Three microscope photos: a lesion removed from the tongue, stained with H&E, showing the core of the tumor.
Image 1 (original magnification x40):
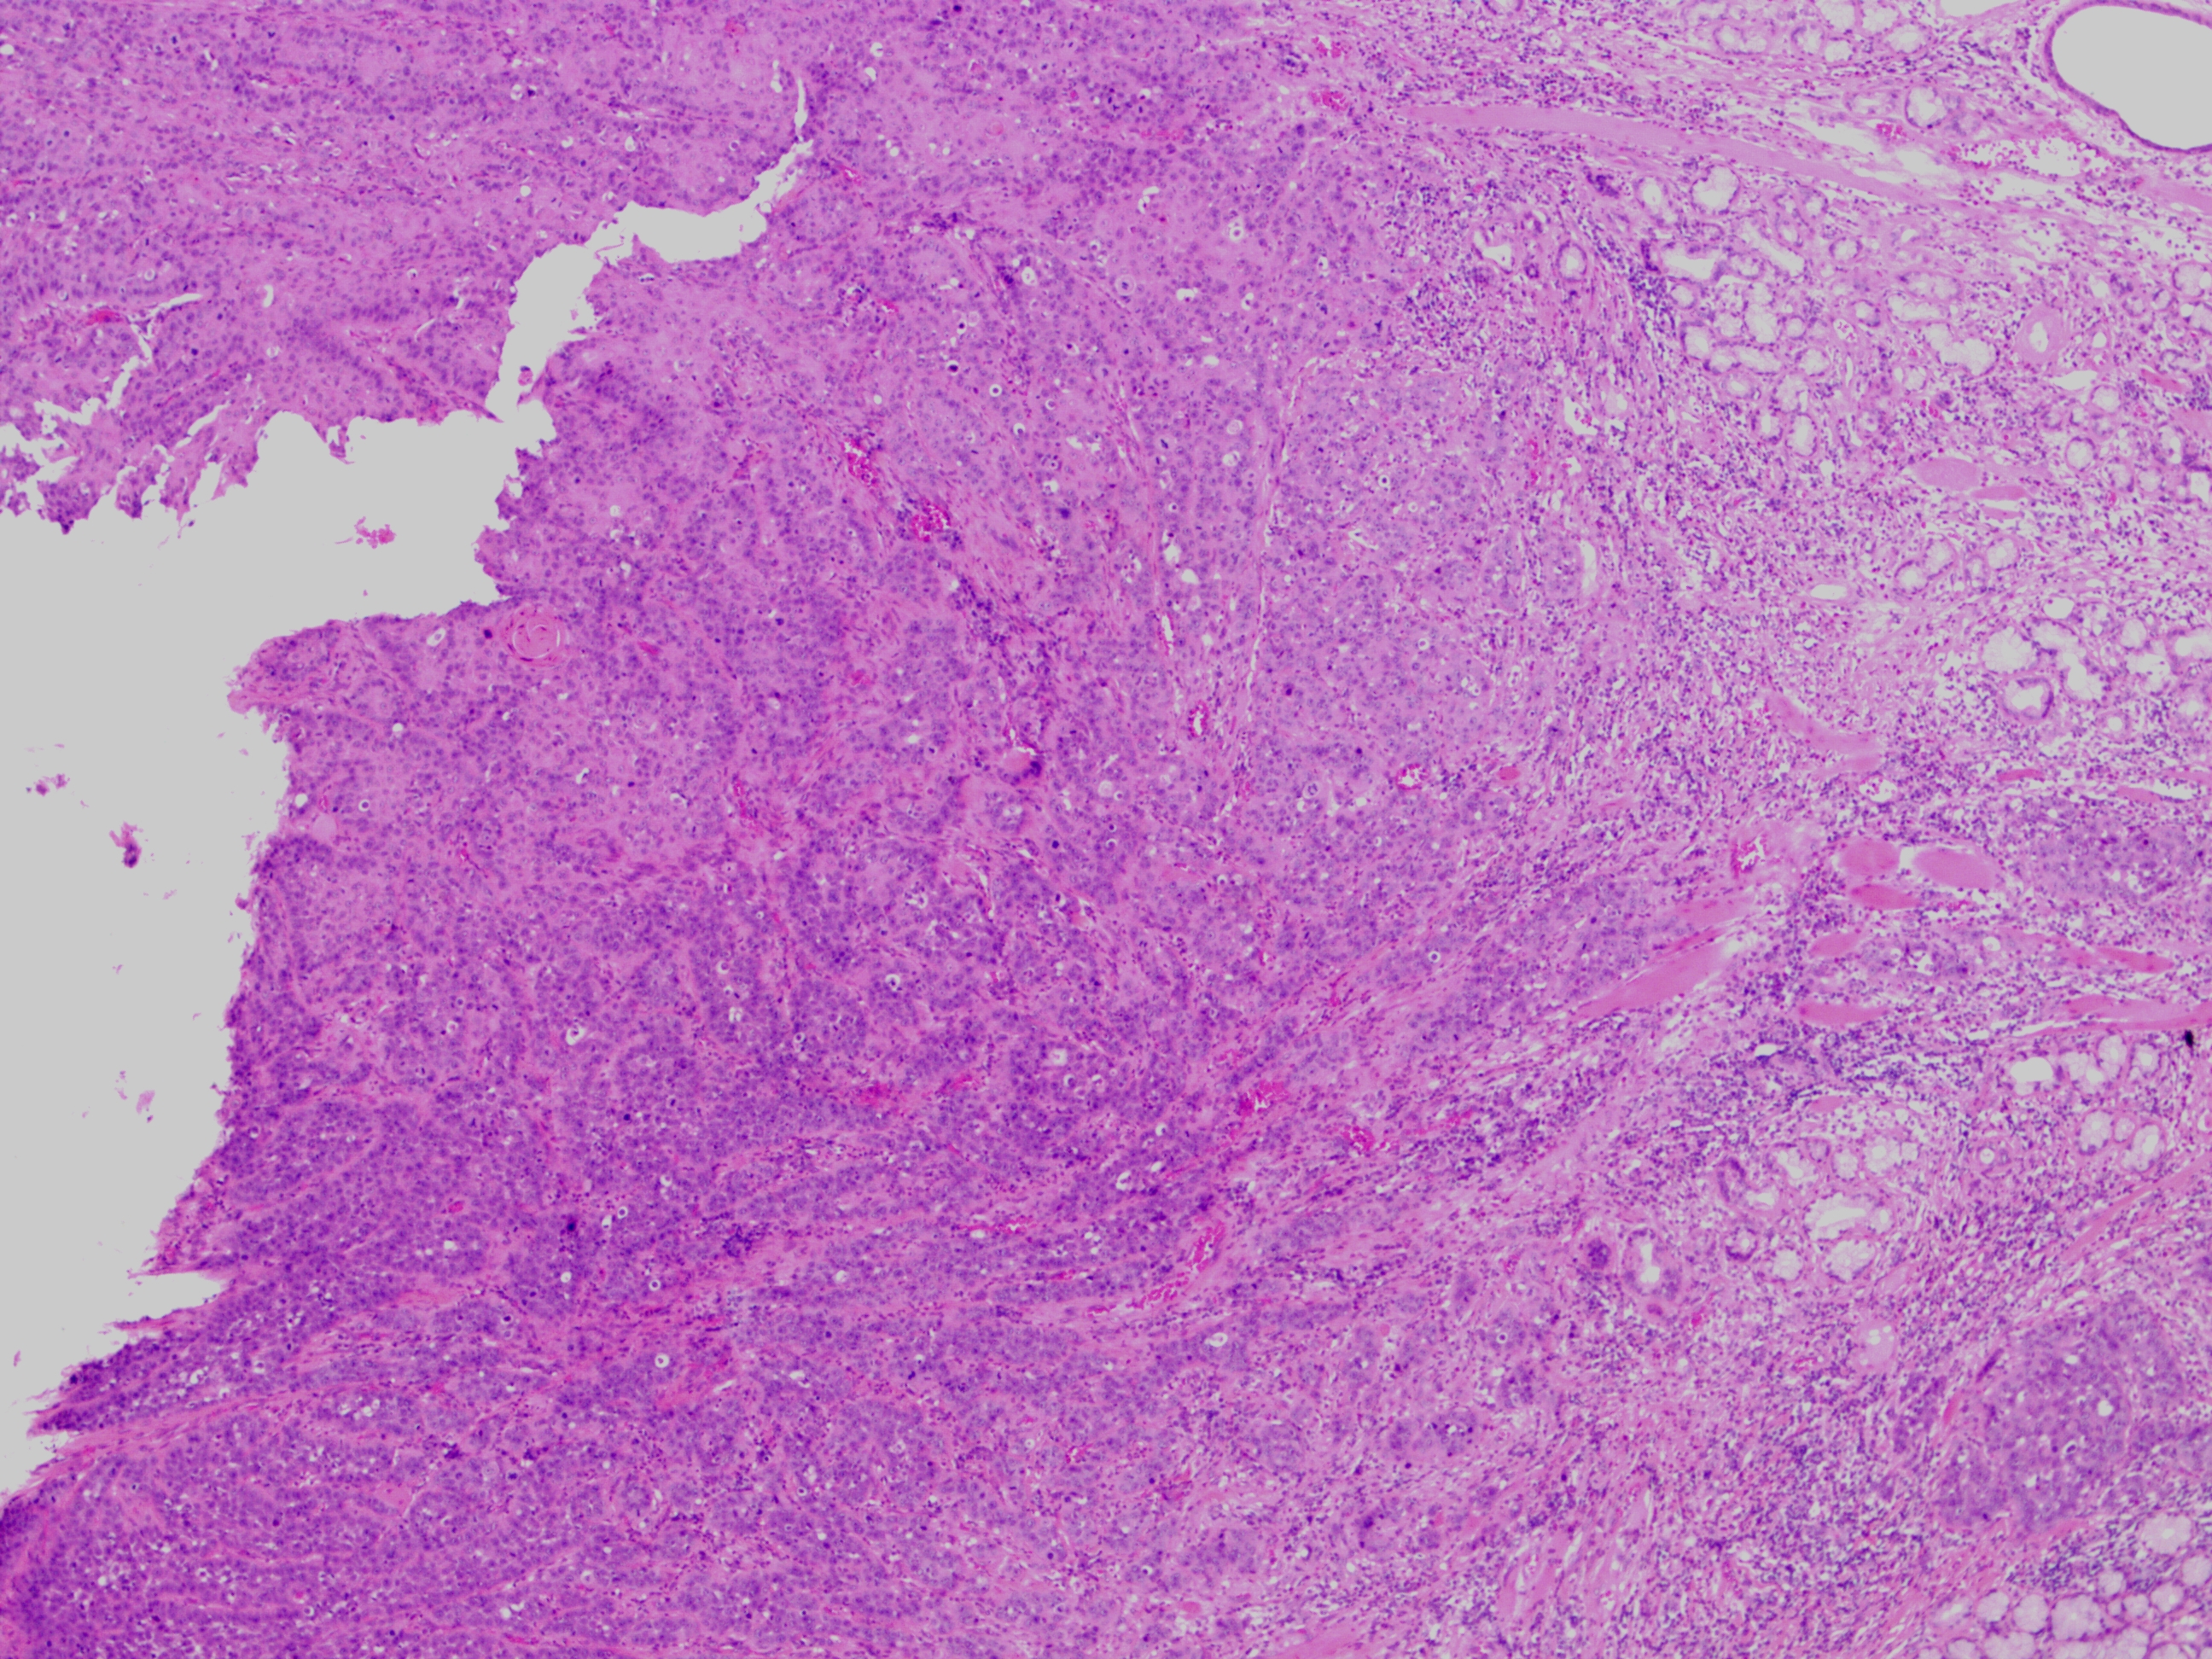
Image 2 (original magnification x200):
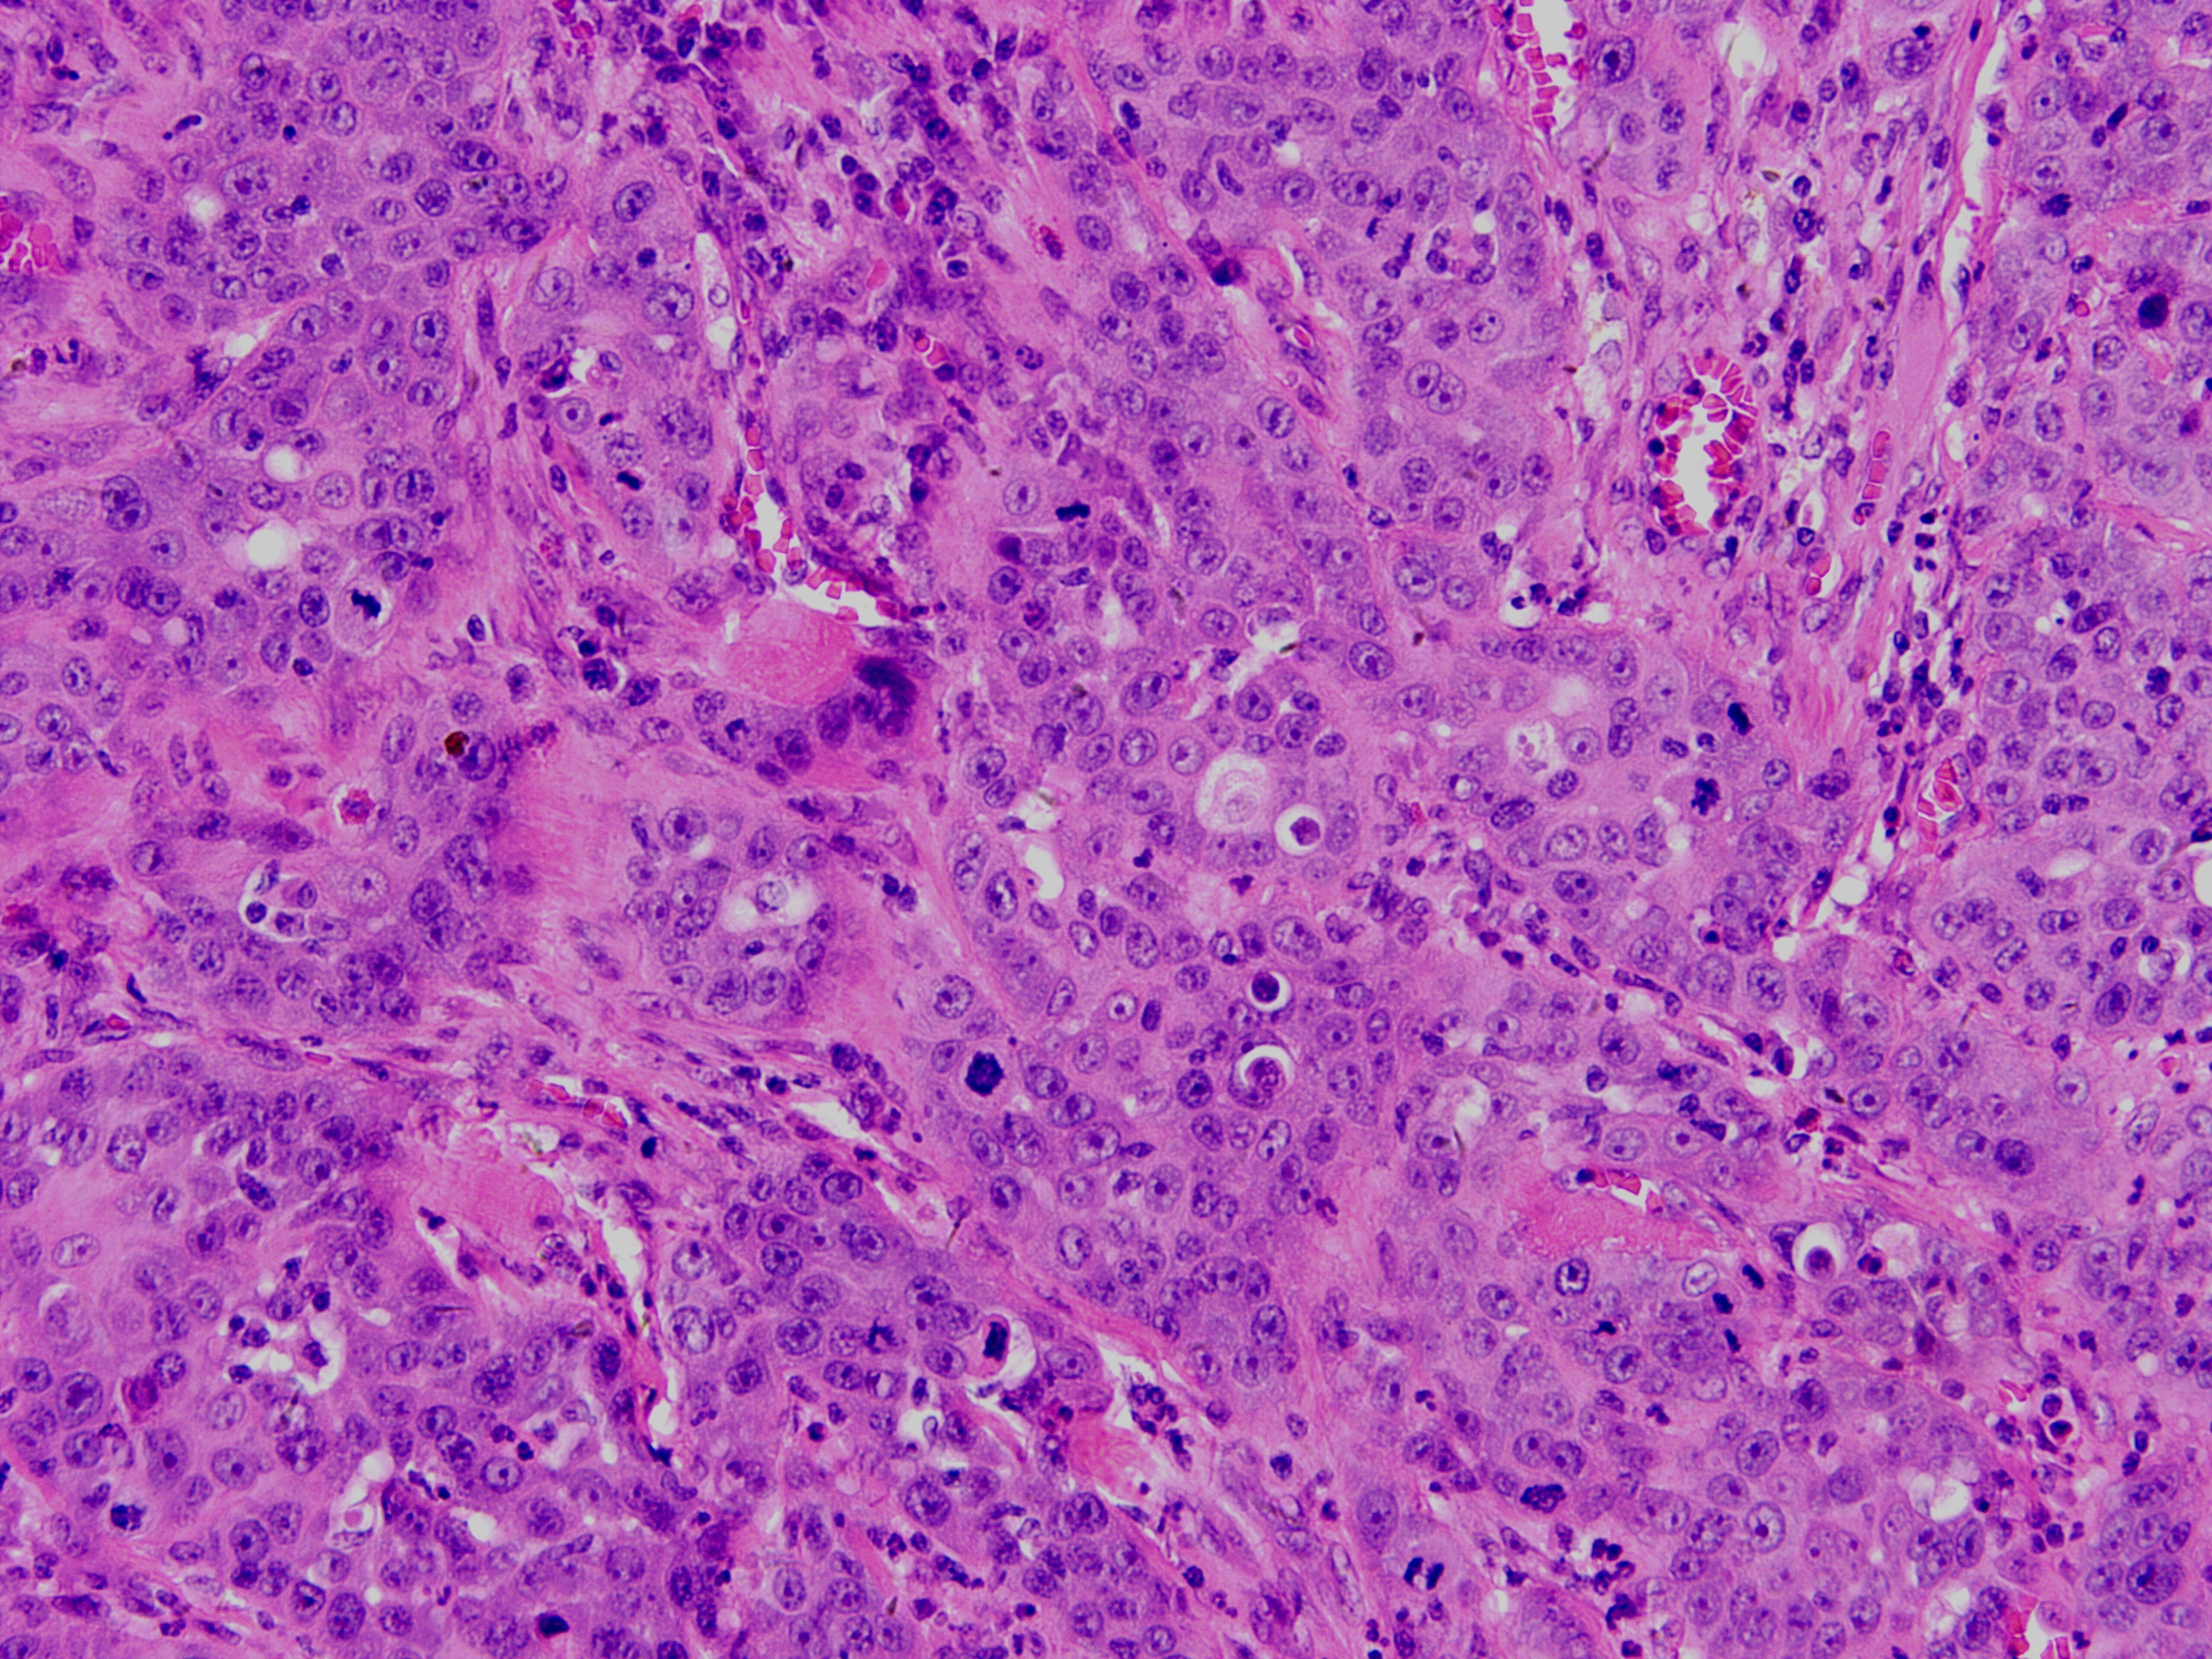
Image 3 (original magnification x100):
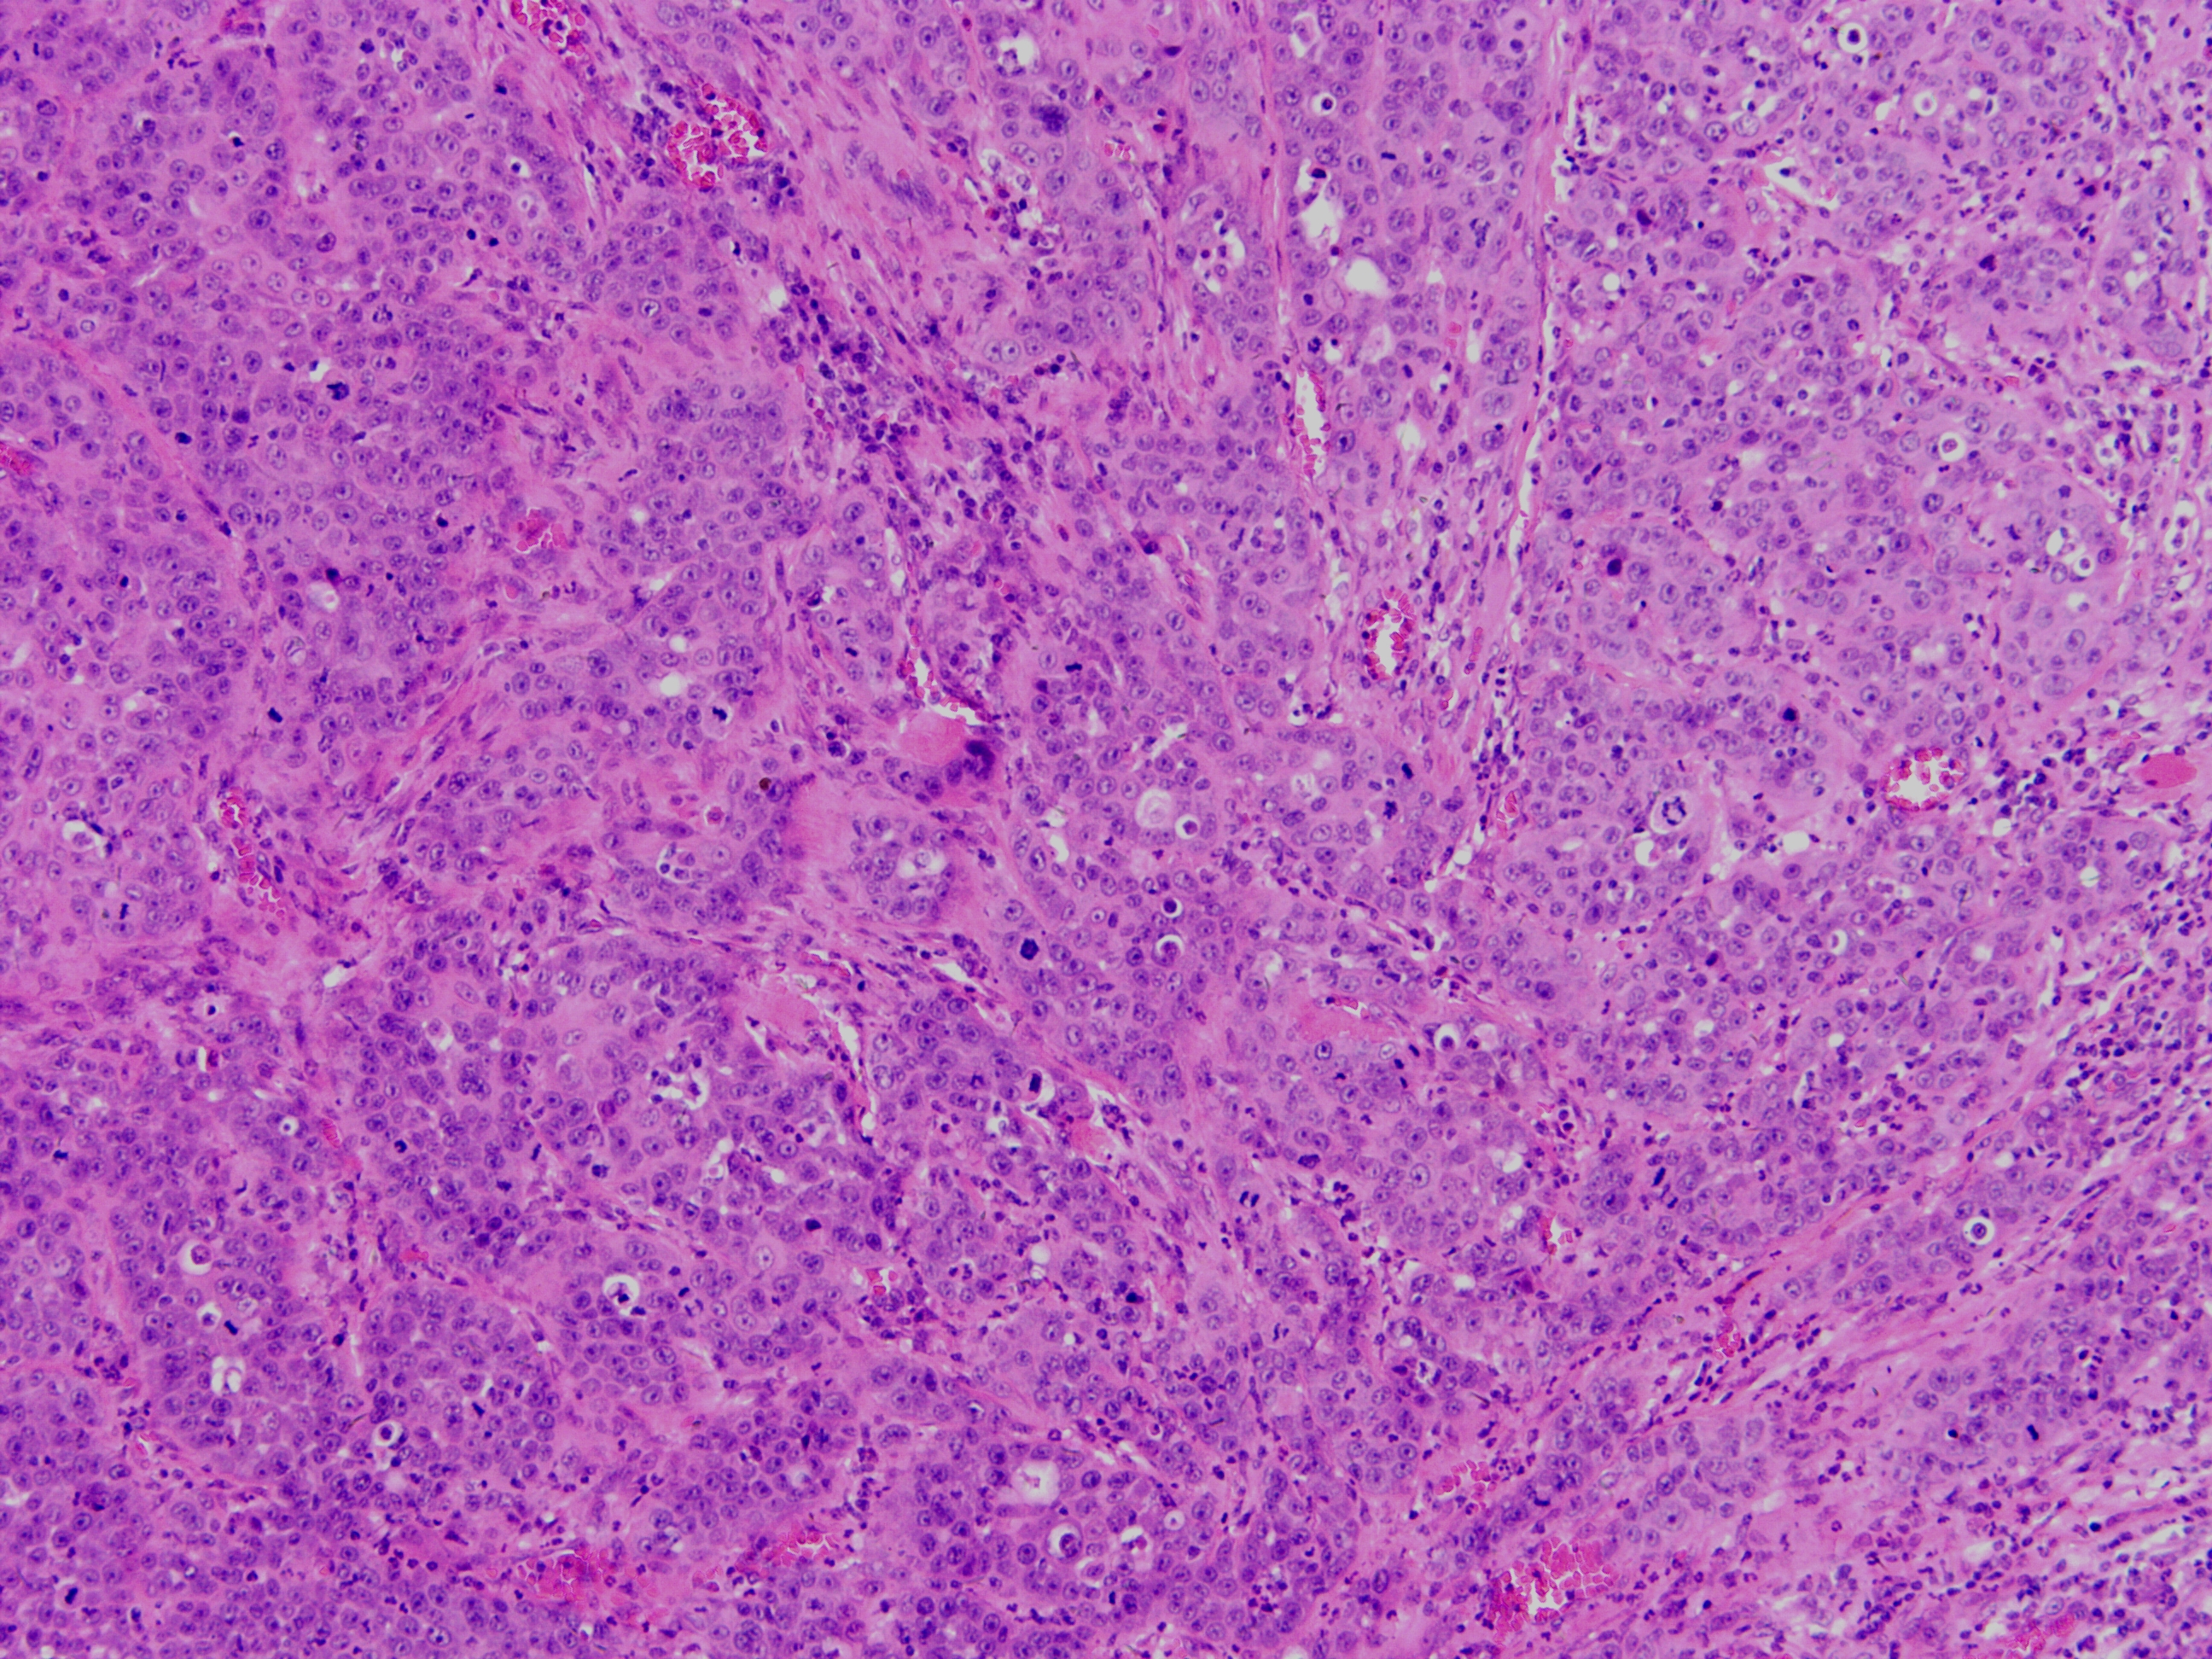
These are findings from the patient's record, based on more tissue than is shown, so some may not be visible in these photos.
Pathology gave a diagnosis of moderately differentiated oral squamous cell carcinoma. The record does not list perineural invasion, vascular invasion or regional lymph node metastasis. The record gives the surgical margin as clear of tumor.